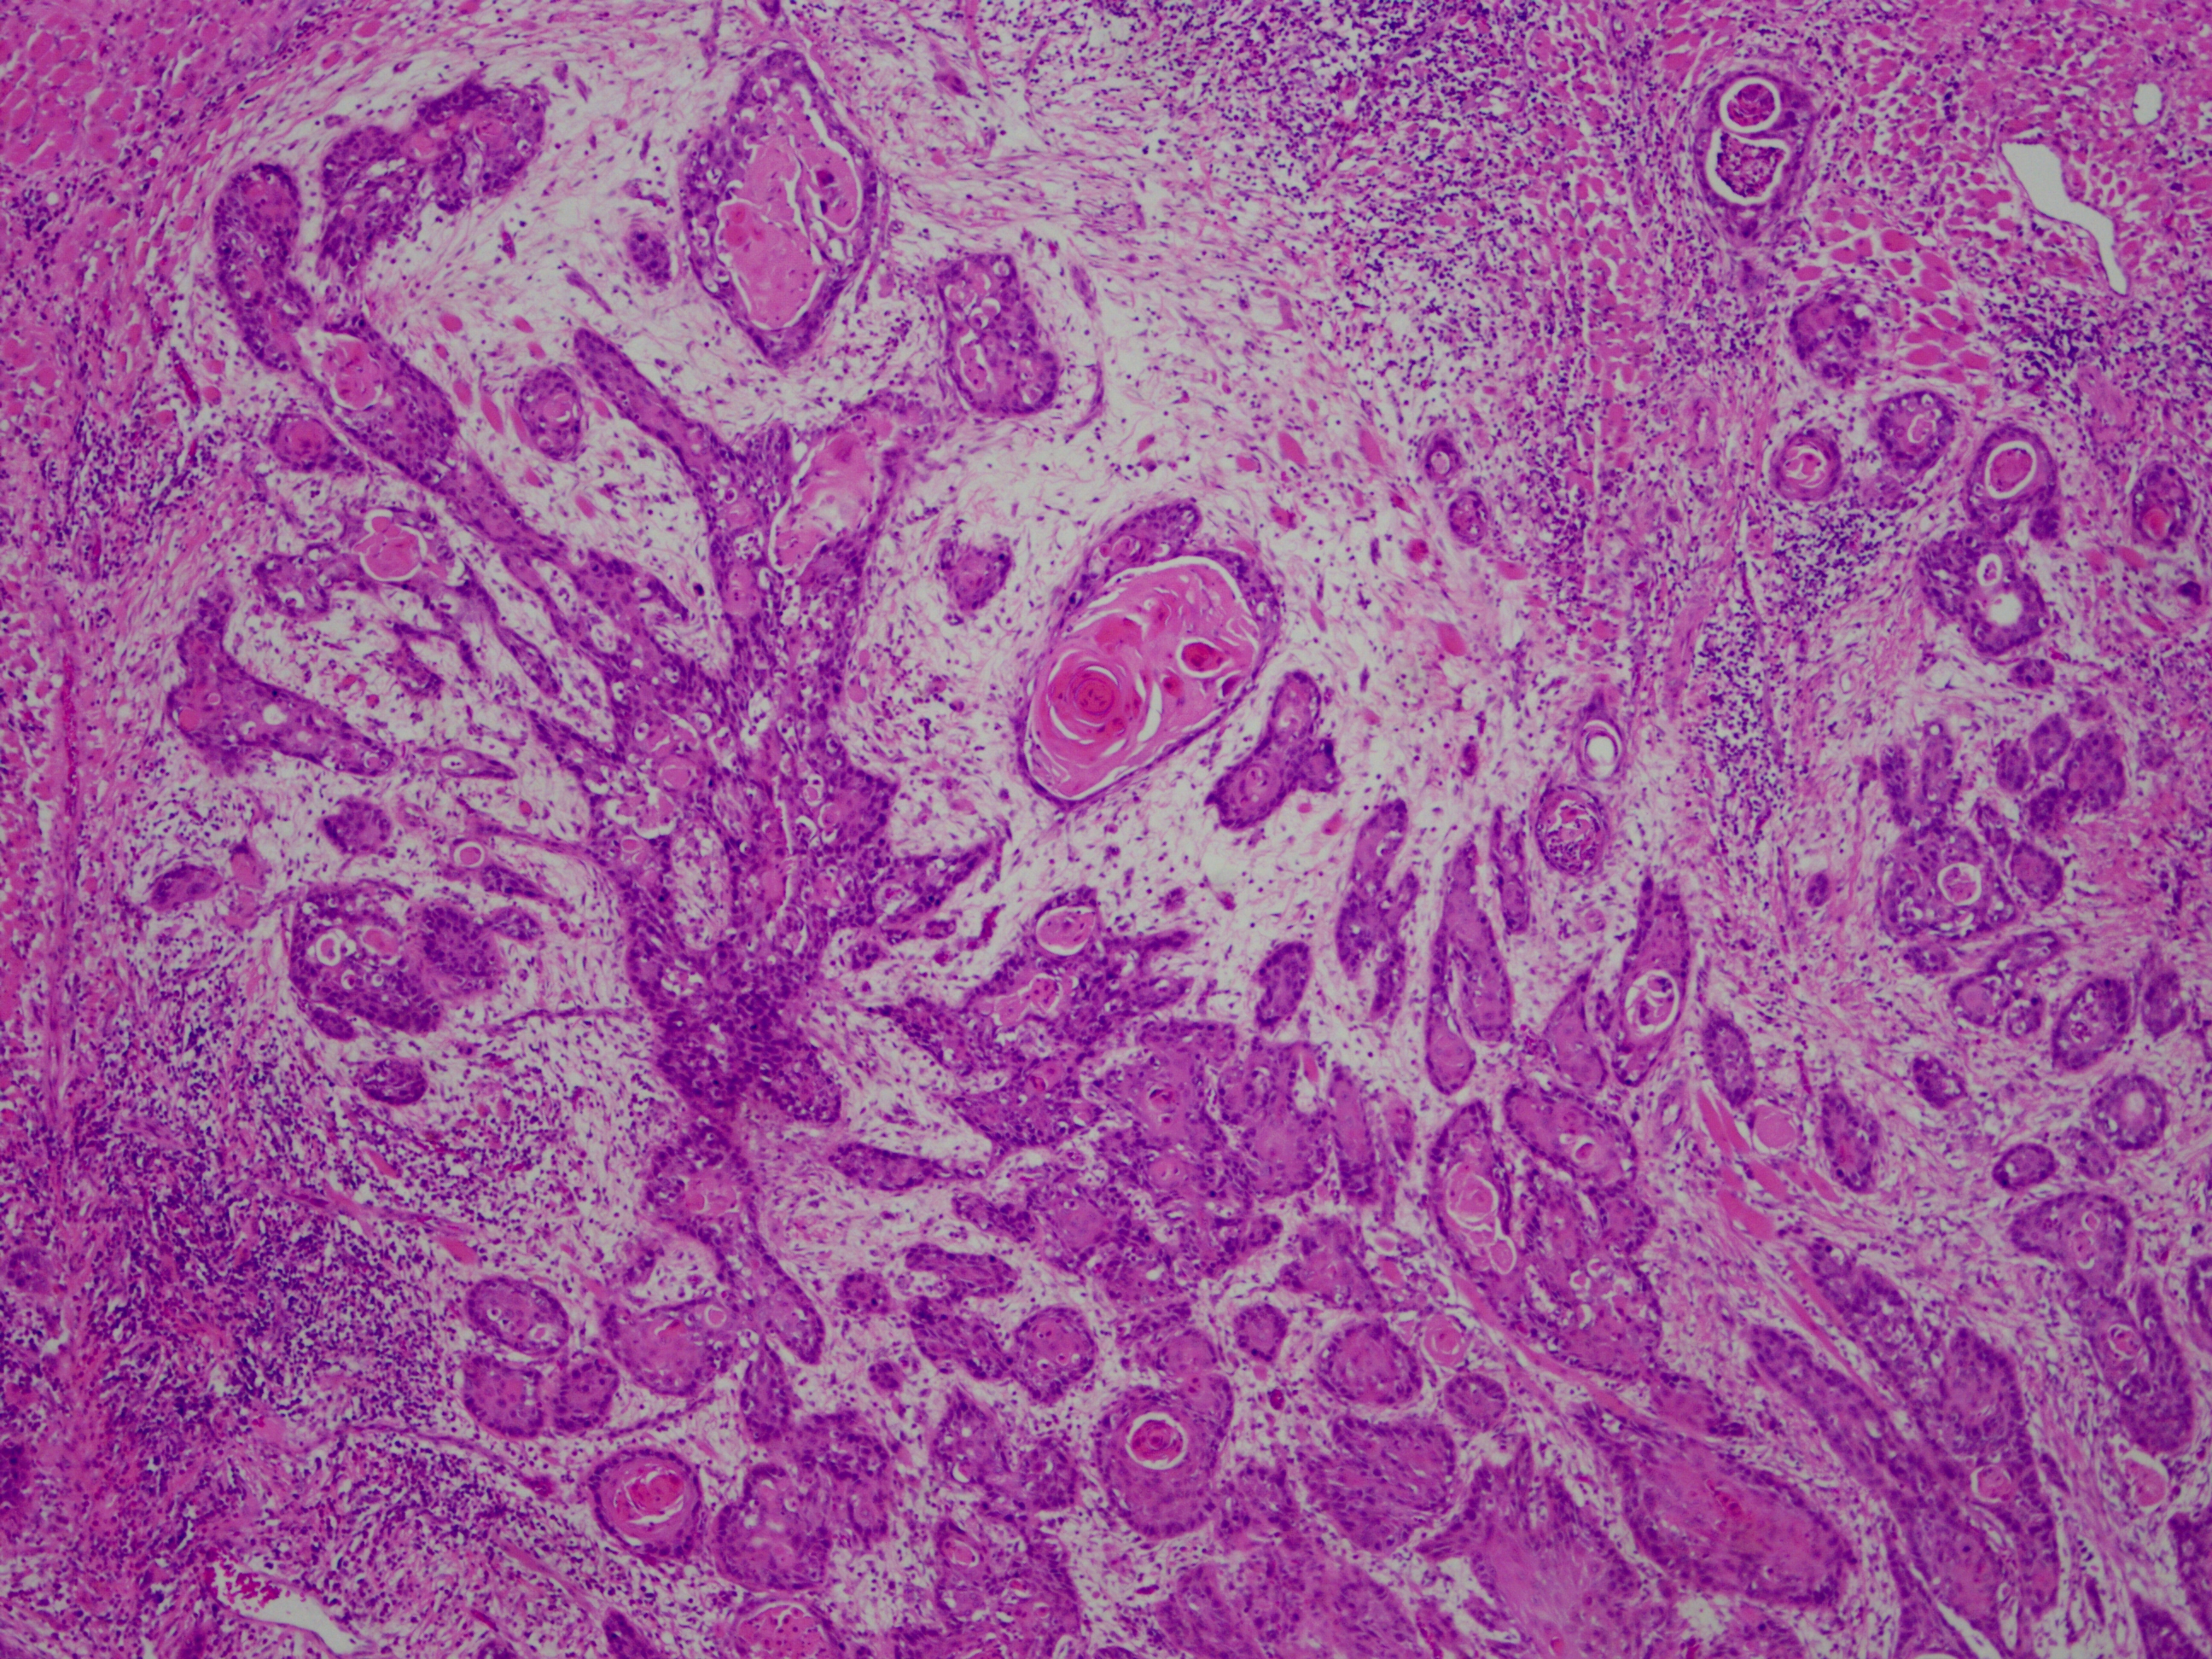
Above: original magnification ×40.
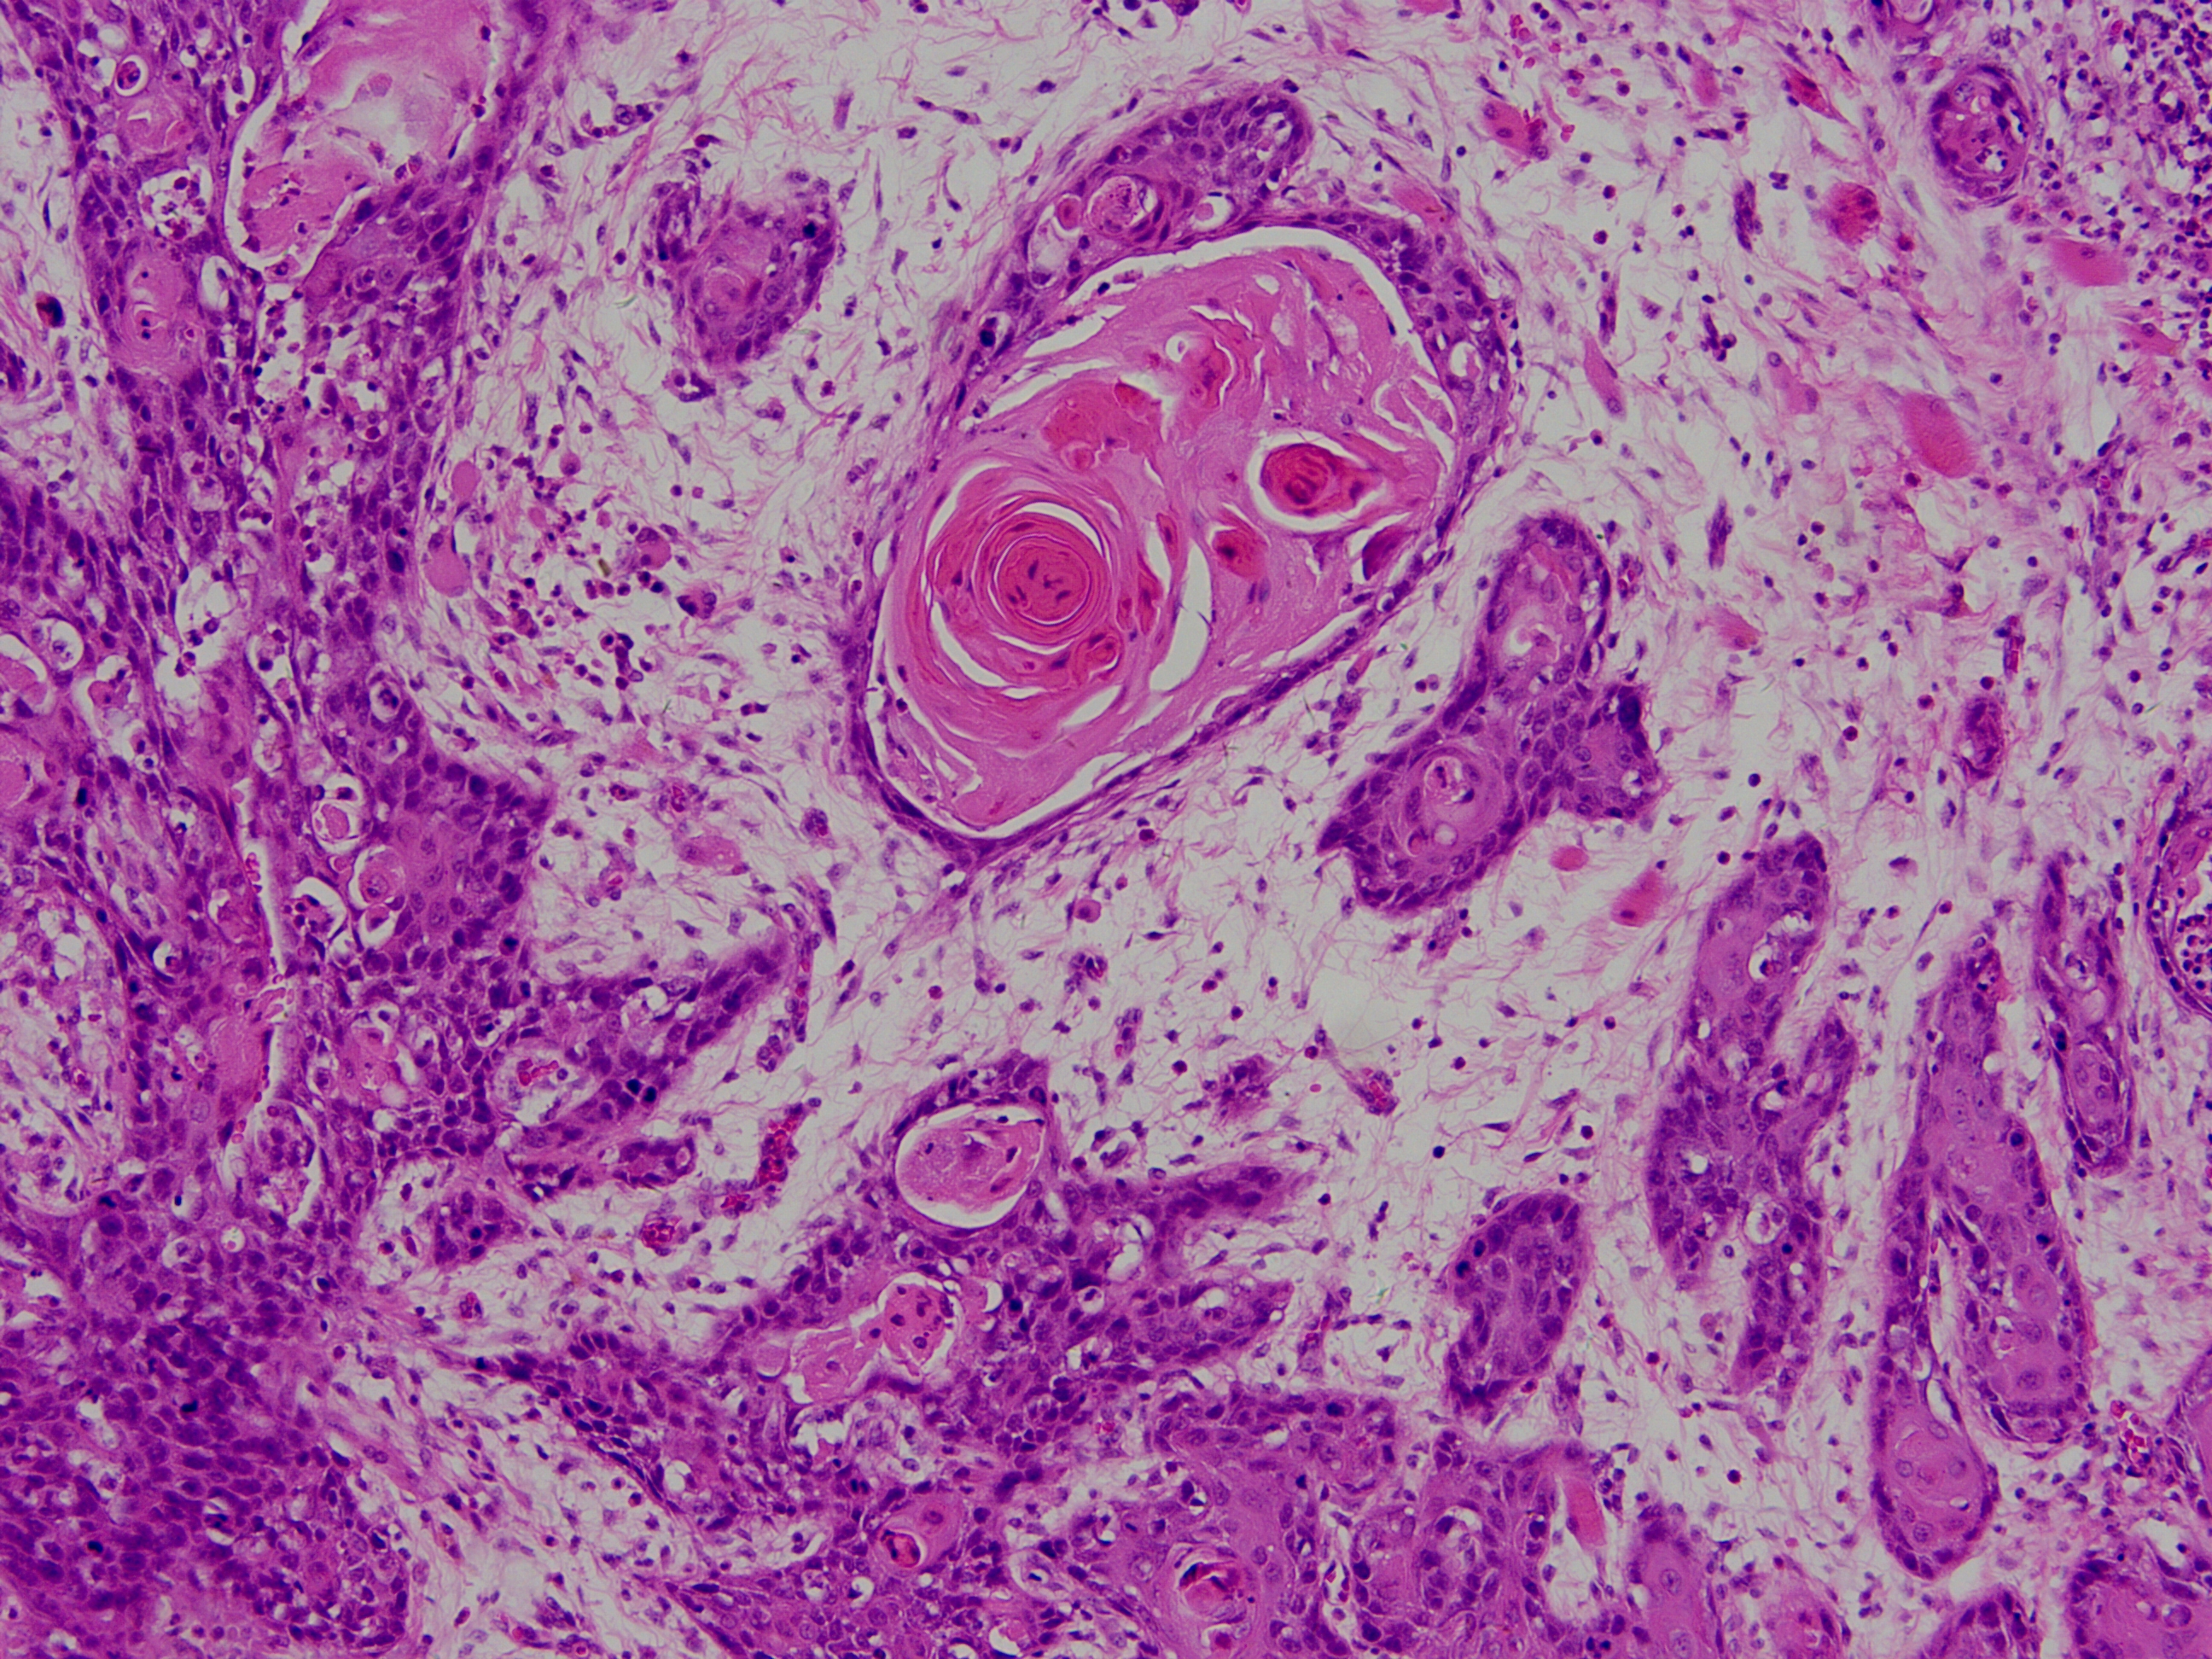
Above: original magnification ×100.
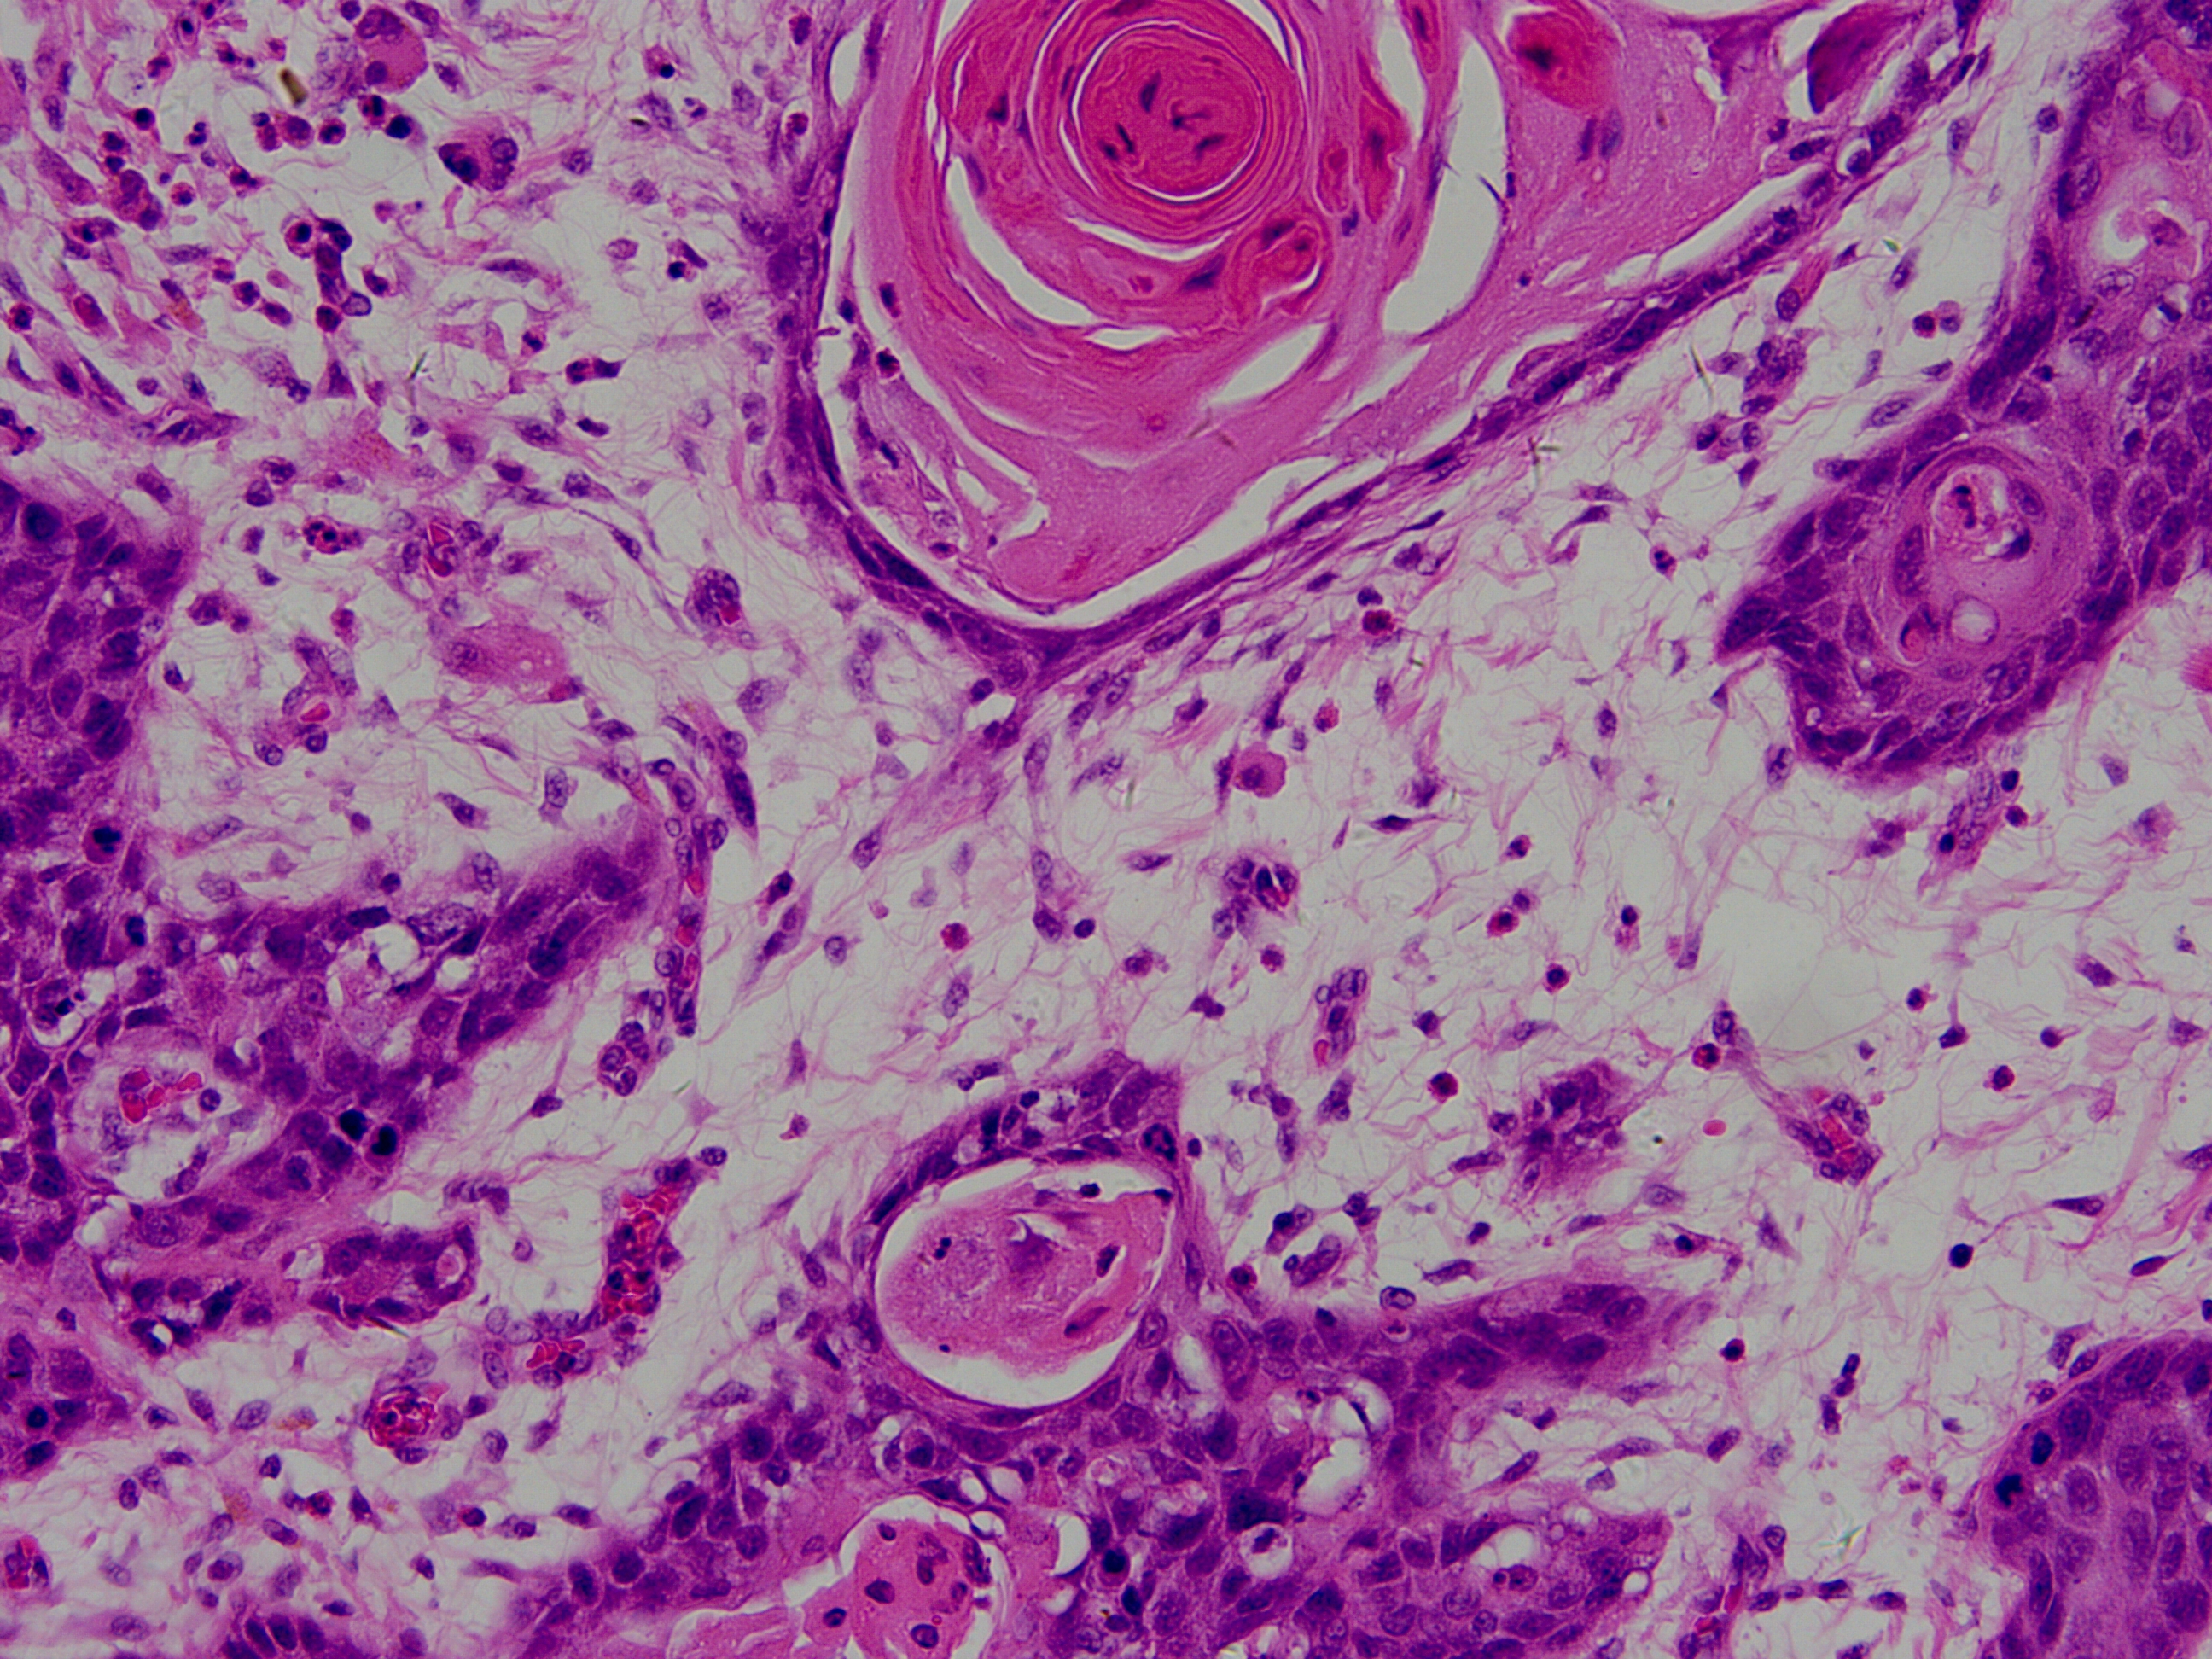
Above: original magnification ×200.
Light microscopy, hematoxylin and eosin stain, tissue from the tongue. In view is the center of the lesion.
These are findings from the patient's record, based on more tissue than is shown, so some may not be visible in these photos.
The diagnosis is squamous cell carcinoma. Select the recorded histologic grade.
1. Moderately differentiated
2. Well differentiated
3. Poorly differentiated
Answer: 2. Well differentiated.
The record shows no vascular invasion, perineural invasion or lymph node metastasis. The resection margin was recorded as clear of tumor.